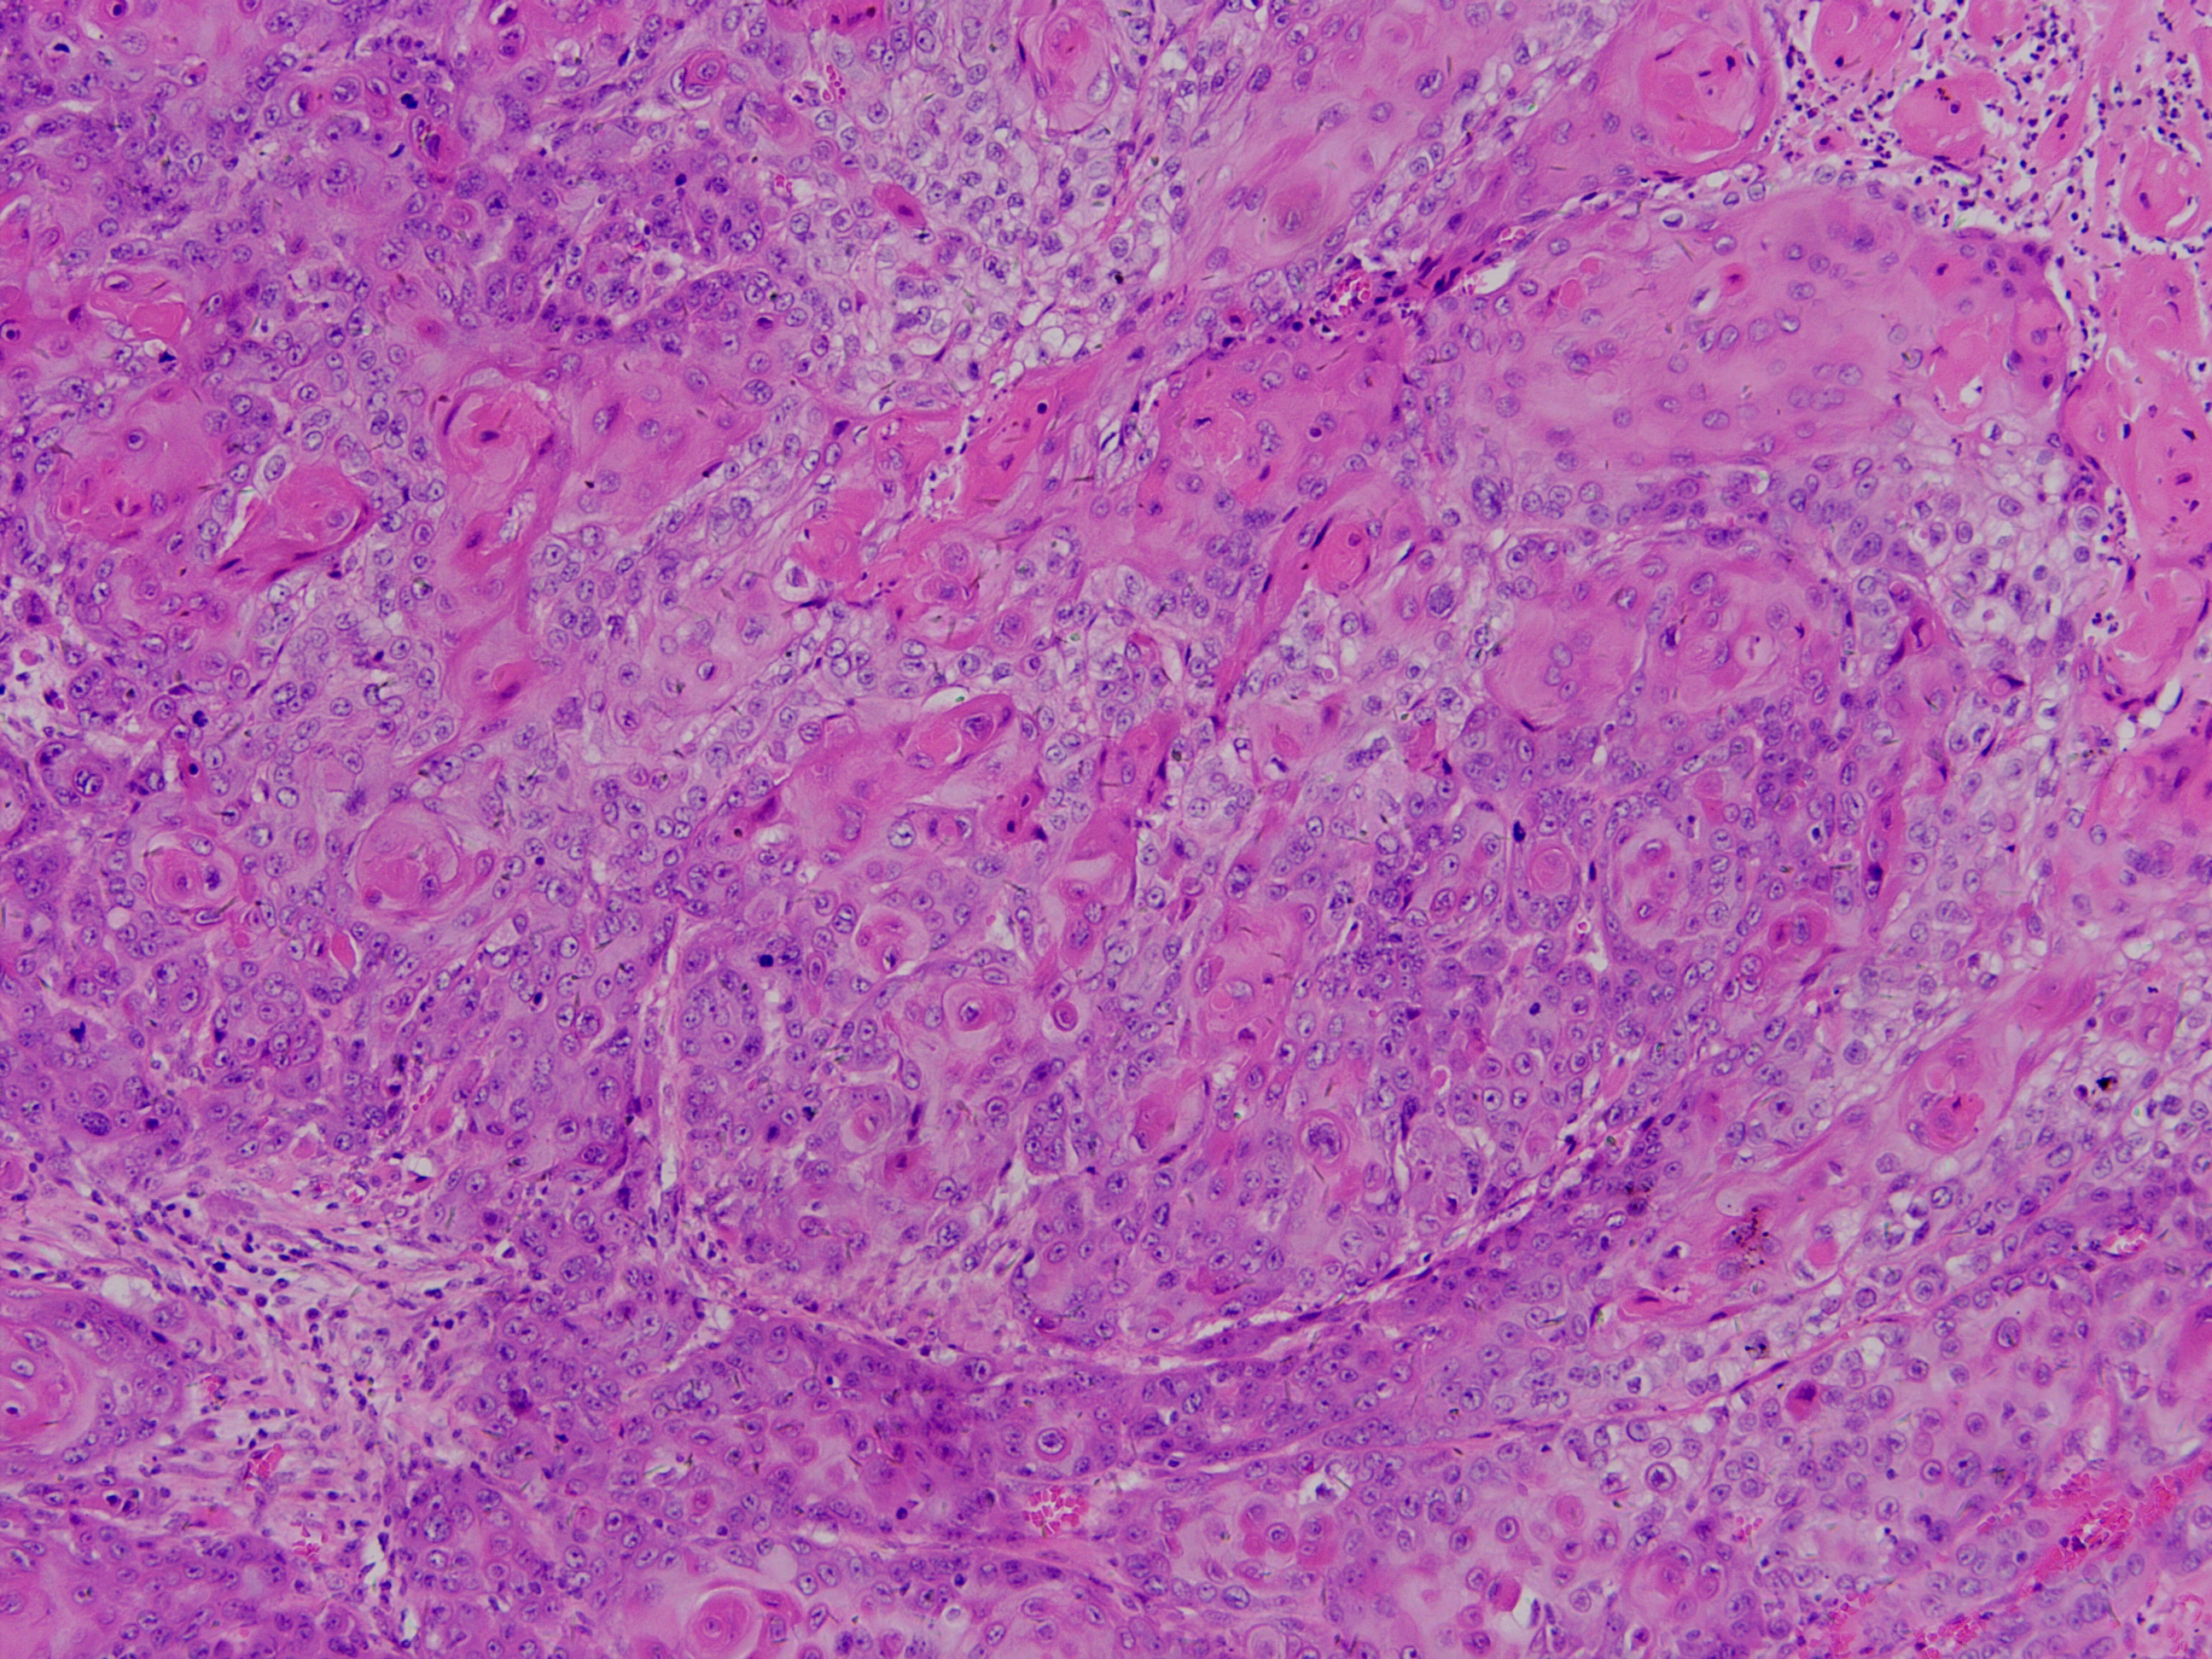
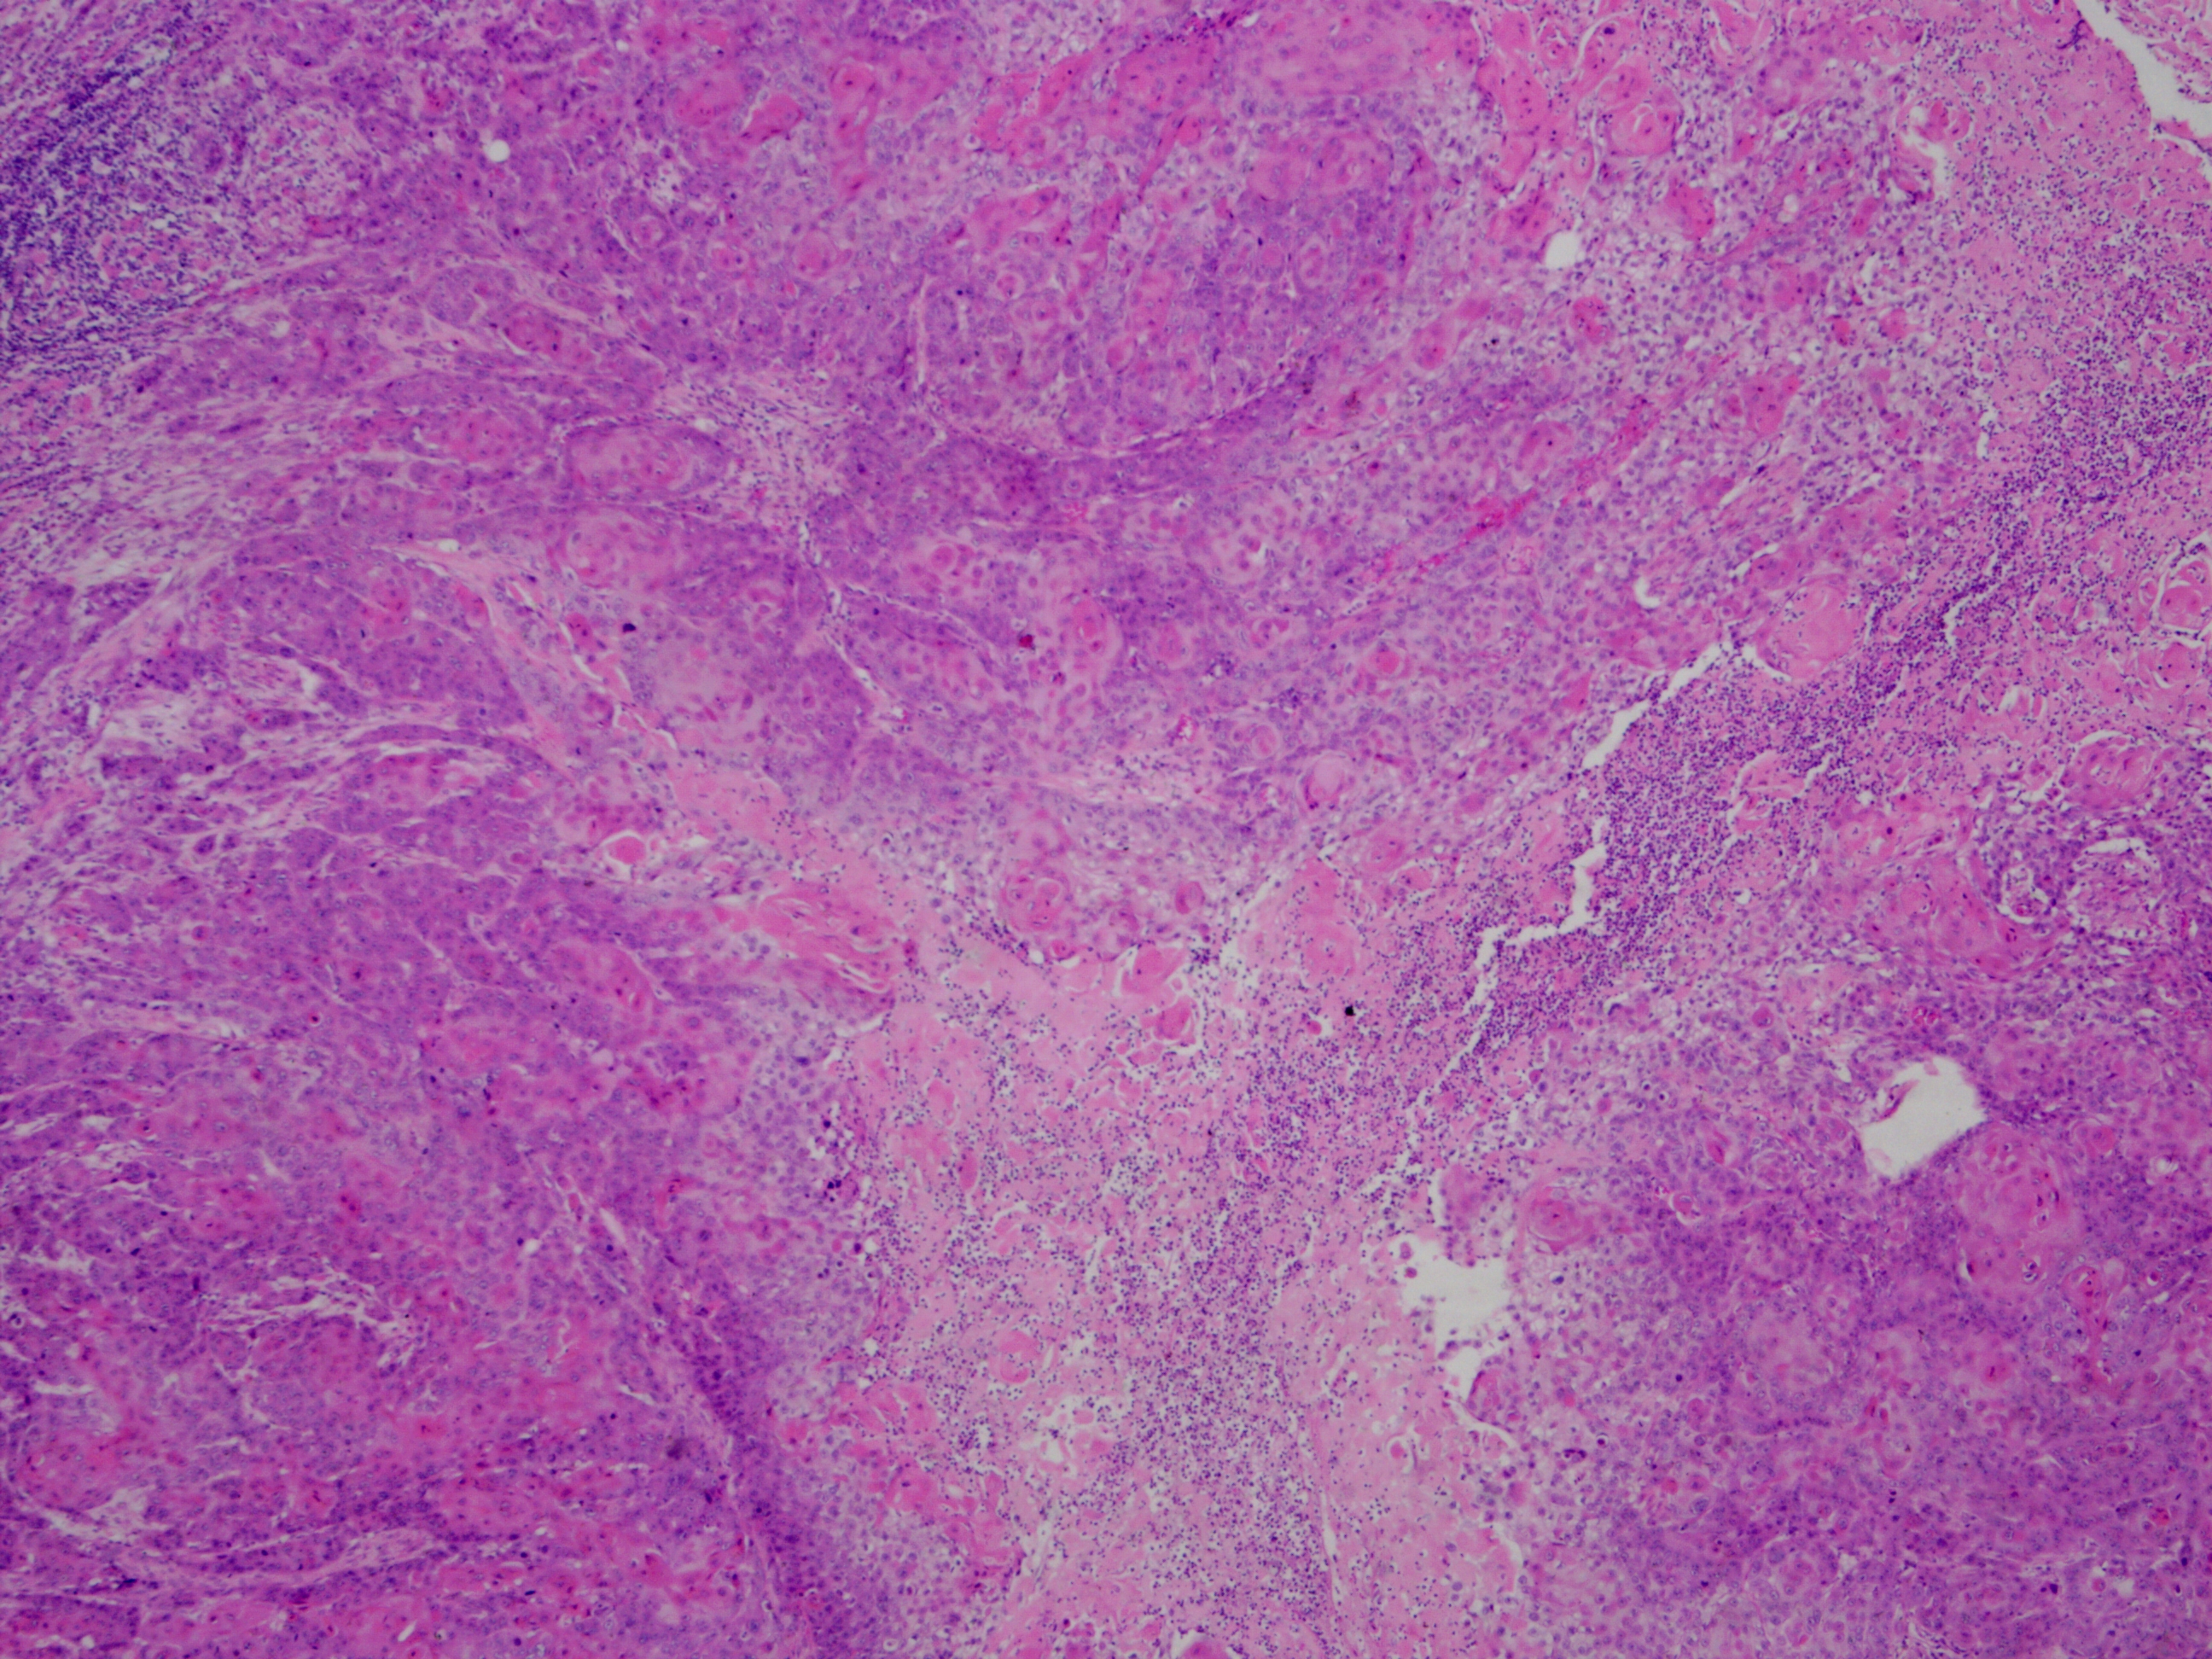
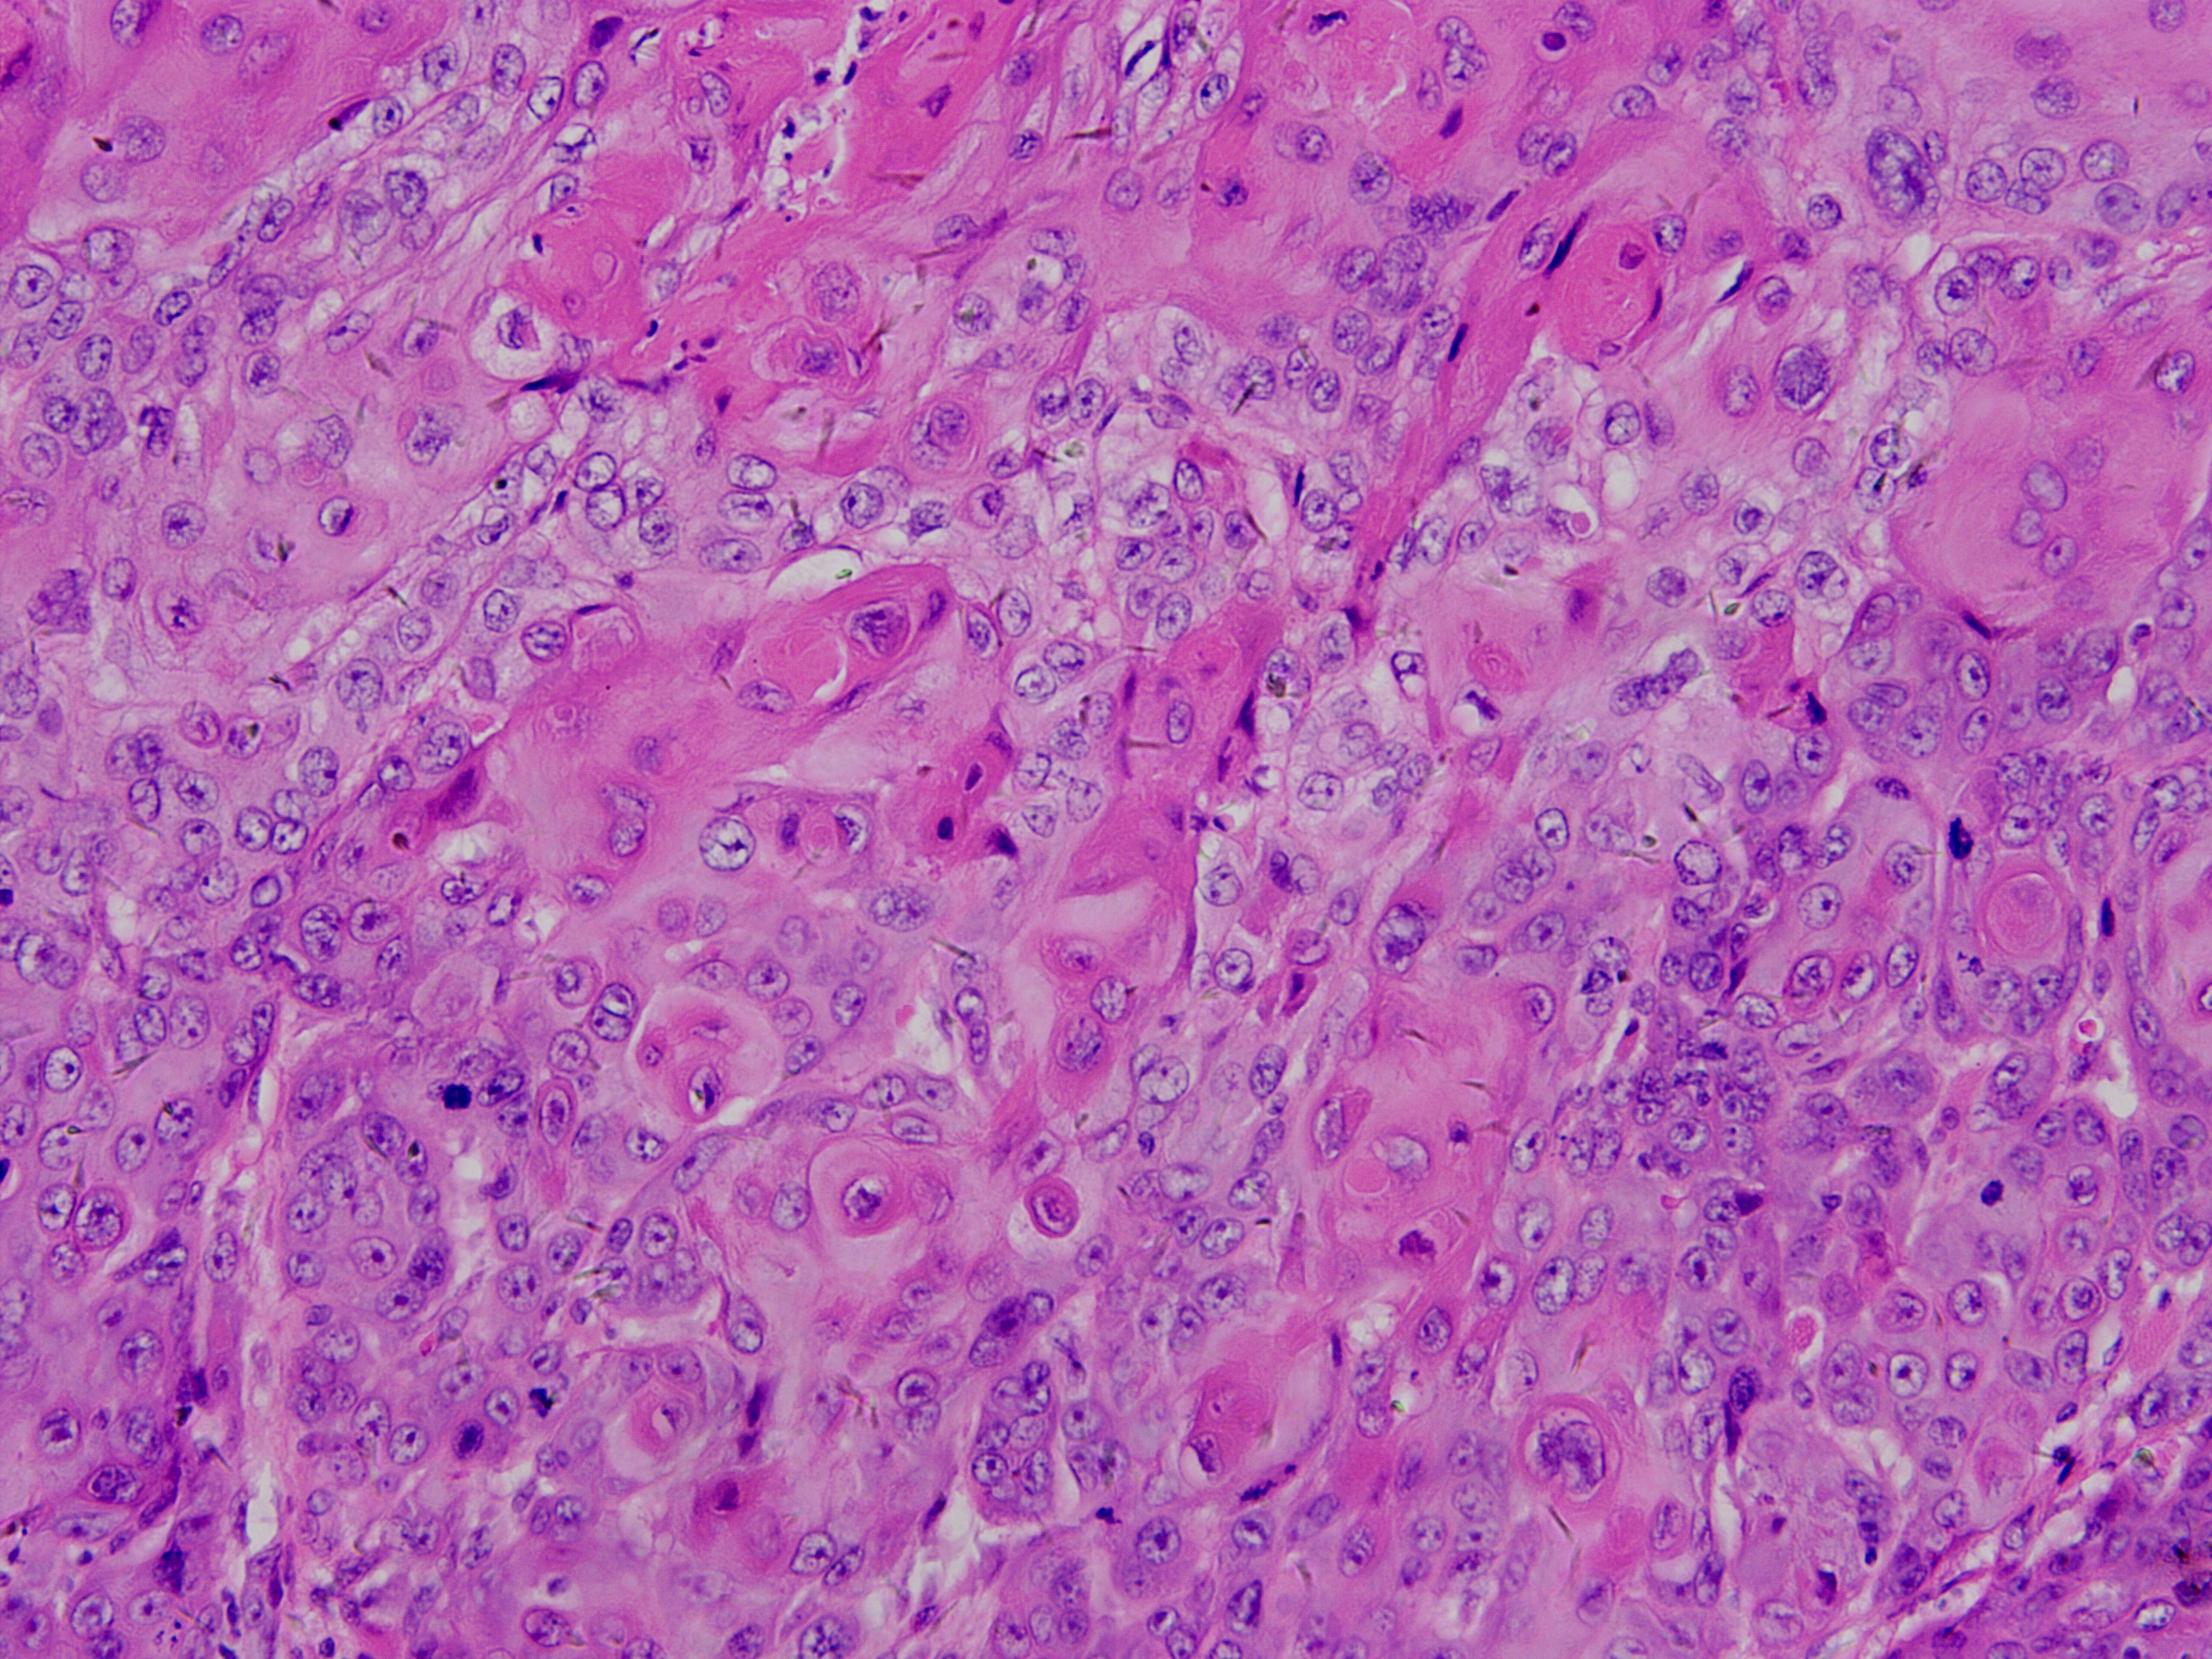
H&E-stained tissue from a patient who had surgery for a lesion of the tongue. The photos show the tumor core at total magnifications of 100×, 40× and 200×, in that order.
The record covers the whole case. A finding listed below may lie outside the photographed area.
Diagnosis: oral squamous cell carcinoma
Histologic grade: moderately differentiated
Intravascular tumor emboli: not recorded
Perineural invasion: not recorded
Regional lymph node metastasis: not recorded
Surgical margin: clear of tumor